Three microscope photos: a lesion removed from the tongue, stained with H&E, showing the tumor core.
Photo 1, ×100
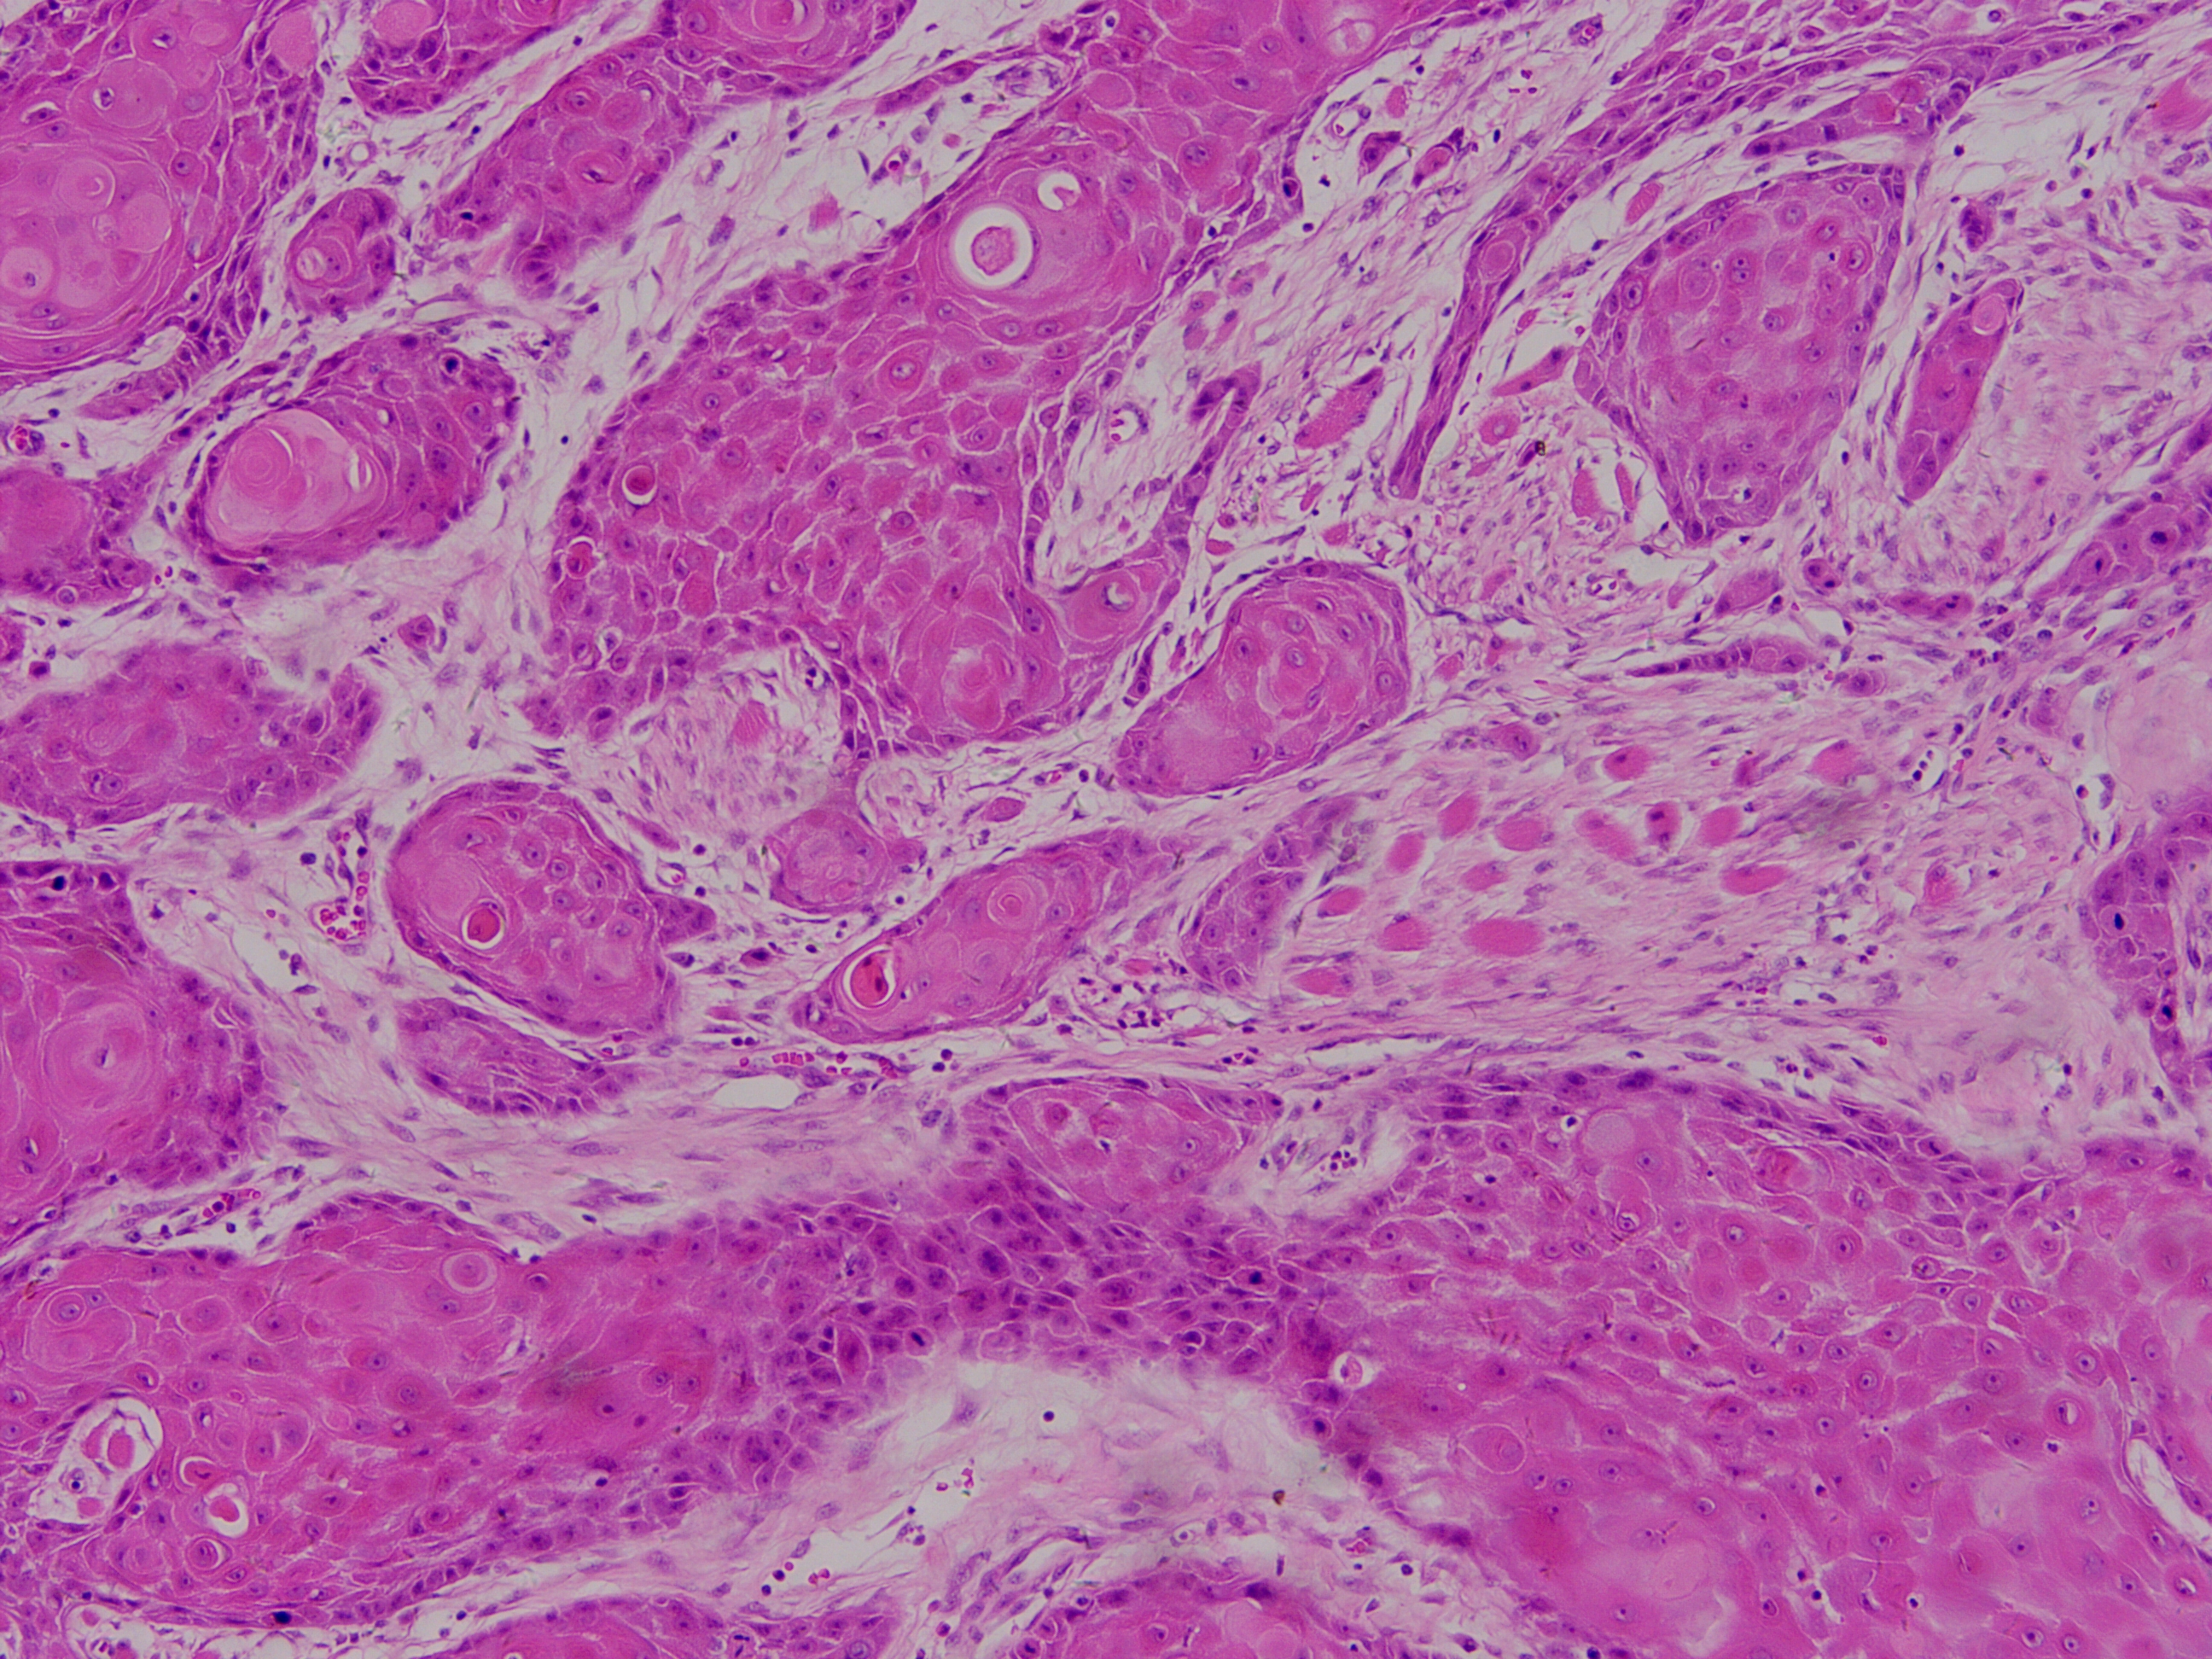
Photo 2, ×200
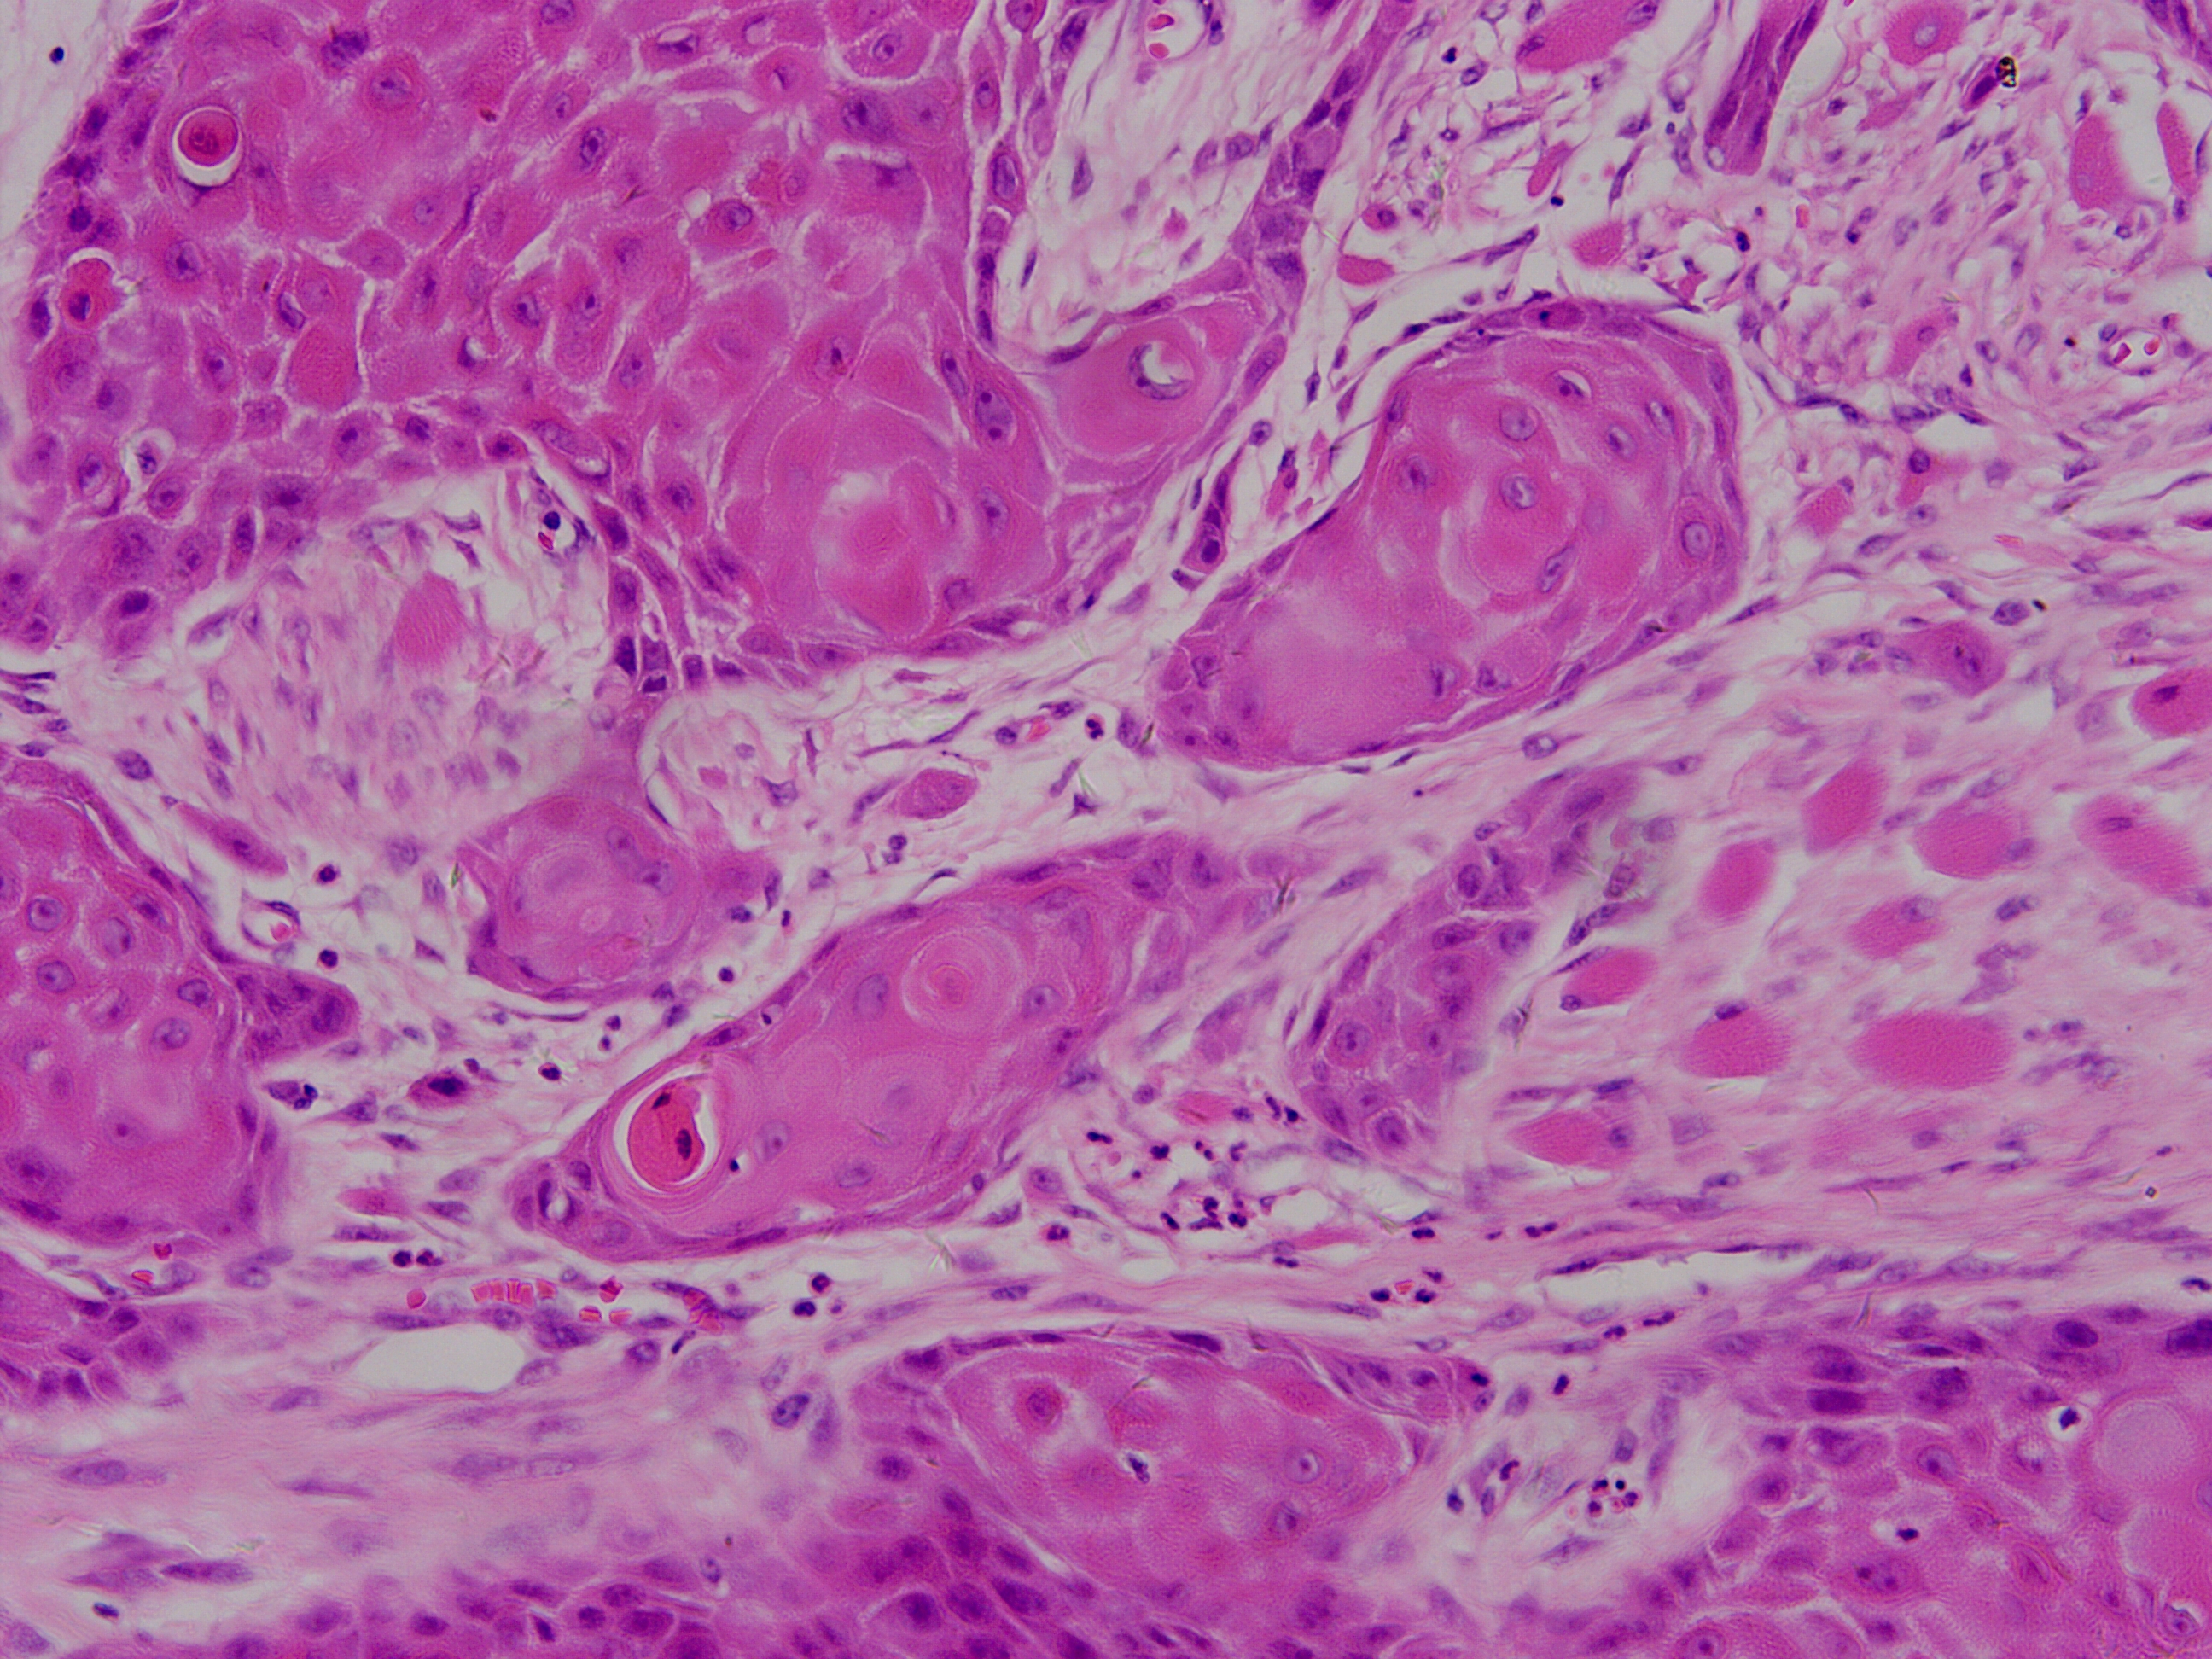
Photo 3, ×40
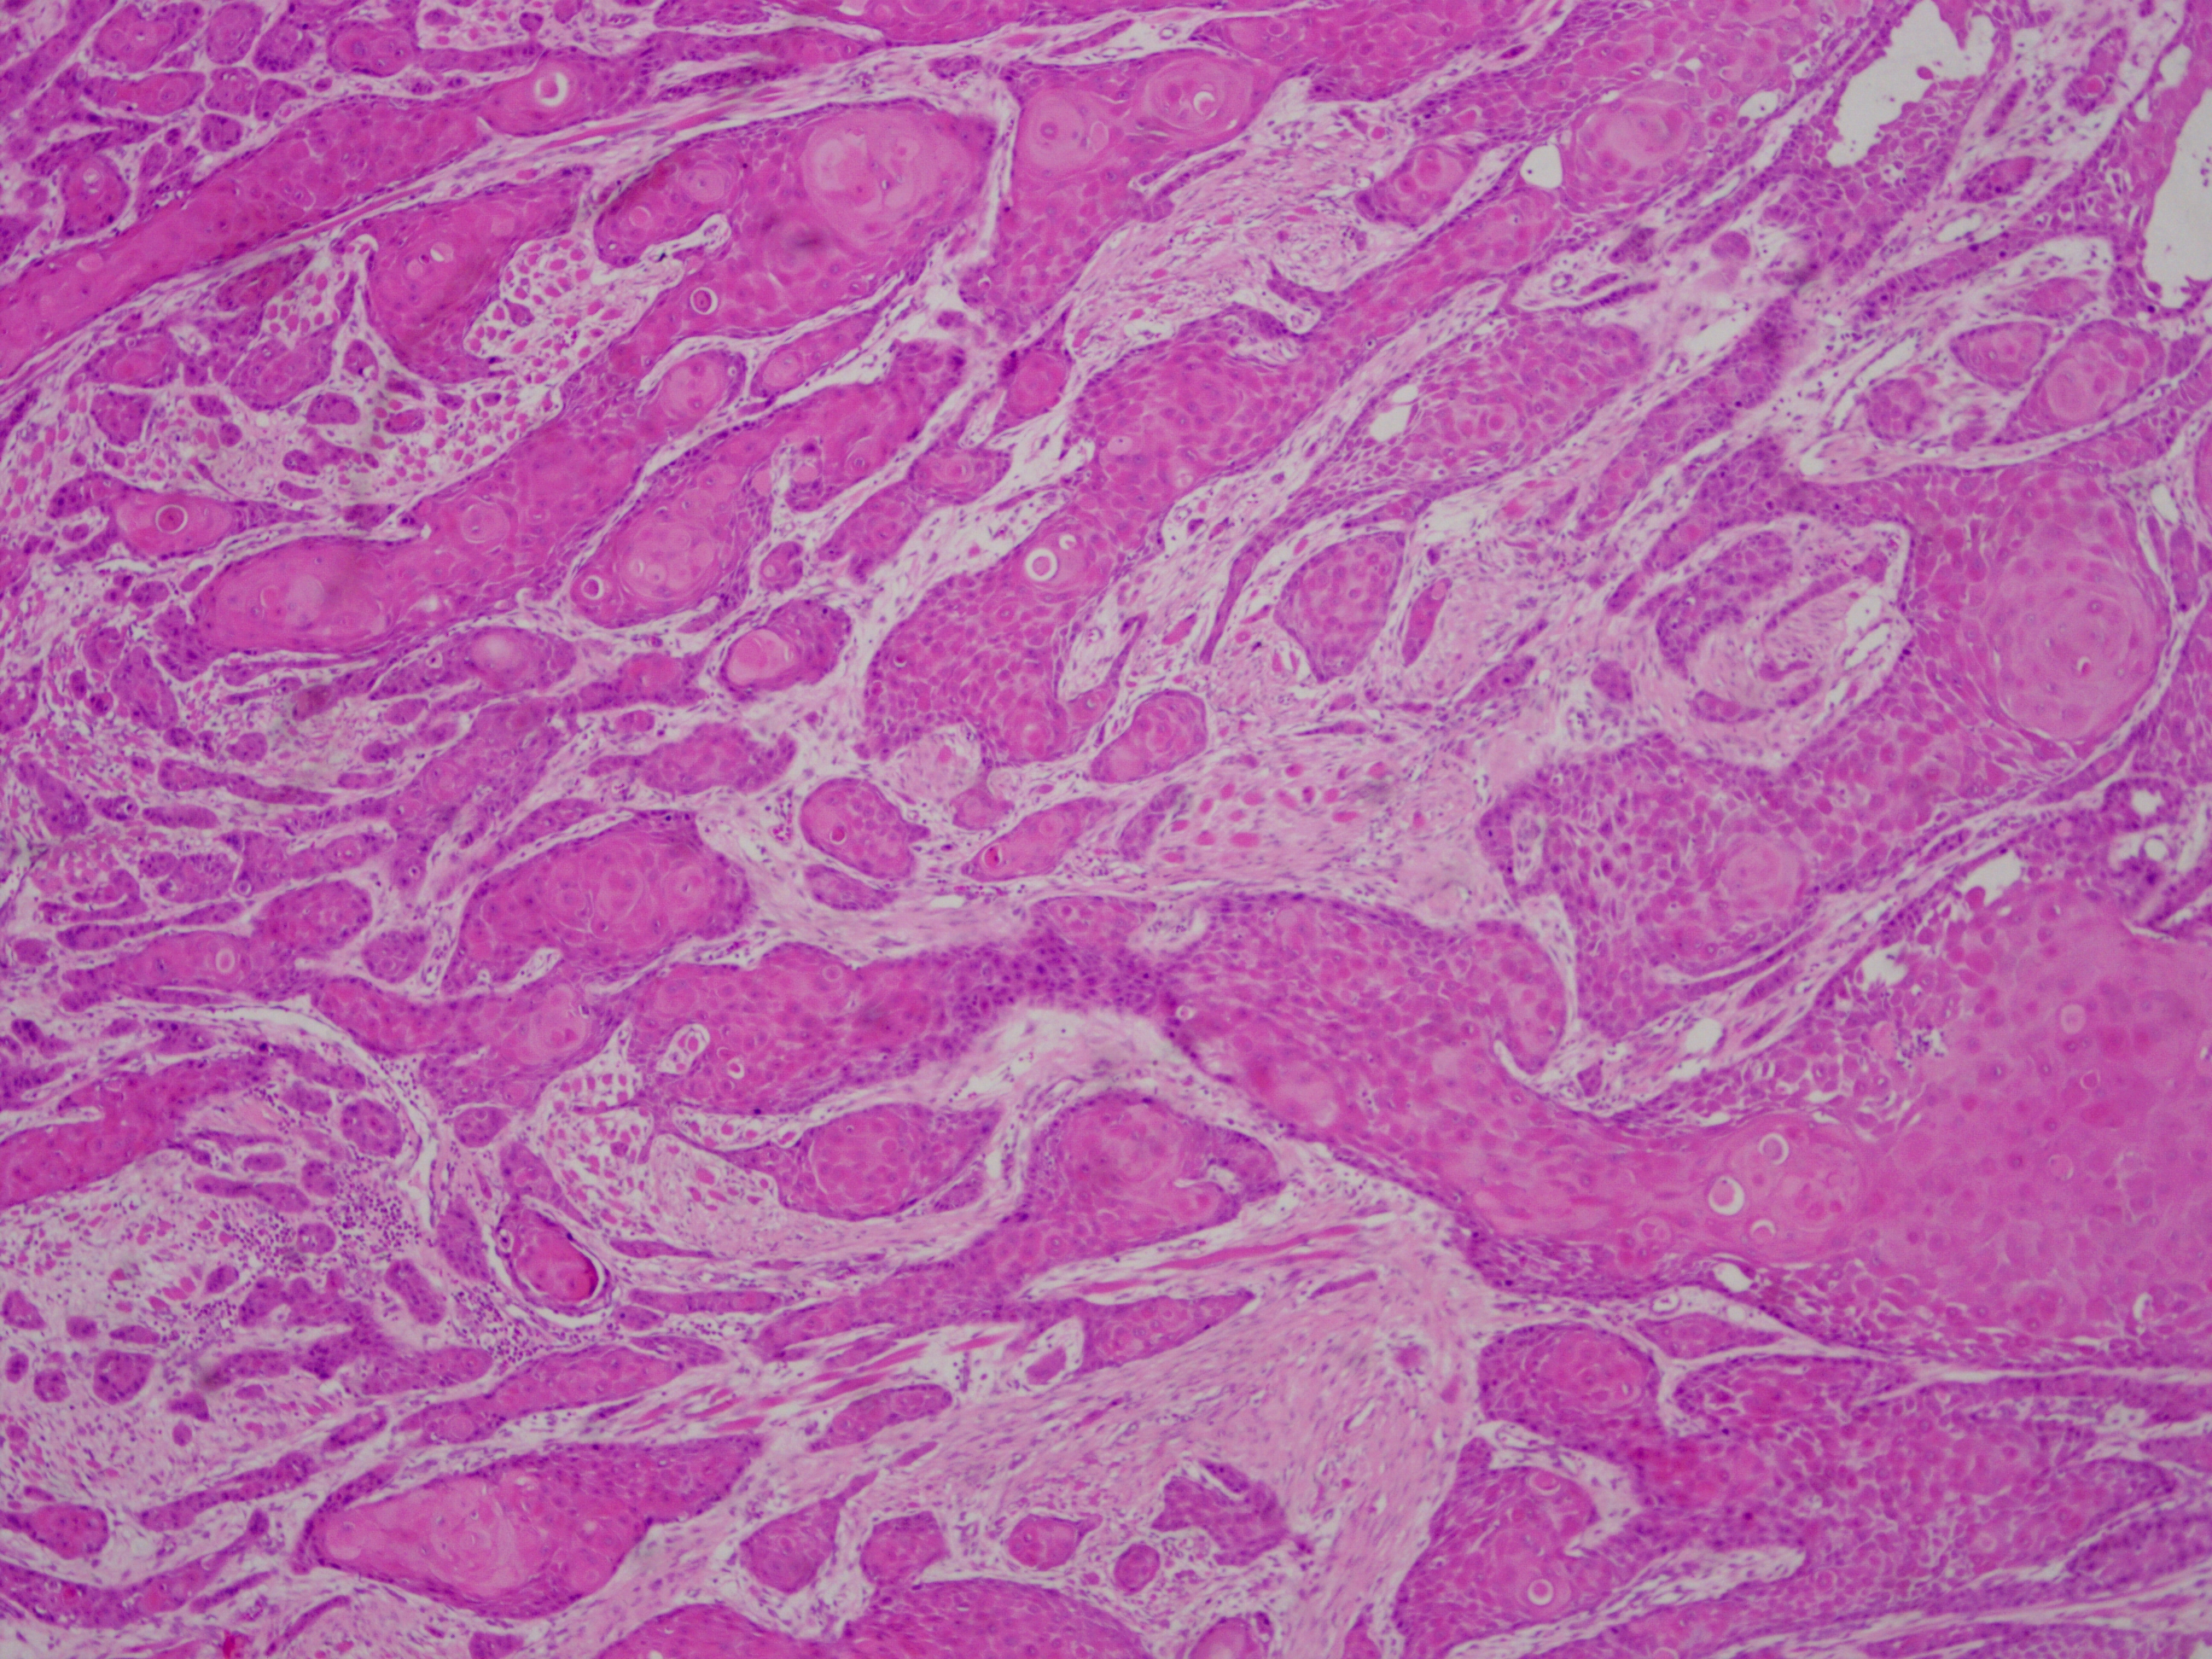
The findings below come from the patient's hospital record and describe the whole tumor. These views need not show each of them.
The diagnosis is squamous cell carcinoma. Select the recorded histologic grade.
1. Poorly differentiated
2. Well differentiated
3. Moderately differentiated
Well differentiated (option 2).
No evidence of vascular invasion, perineural invasion (PNI) or metastasis to head and neck lymph nodes is recorded. The resection margin was recorded as negative.